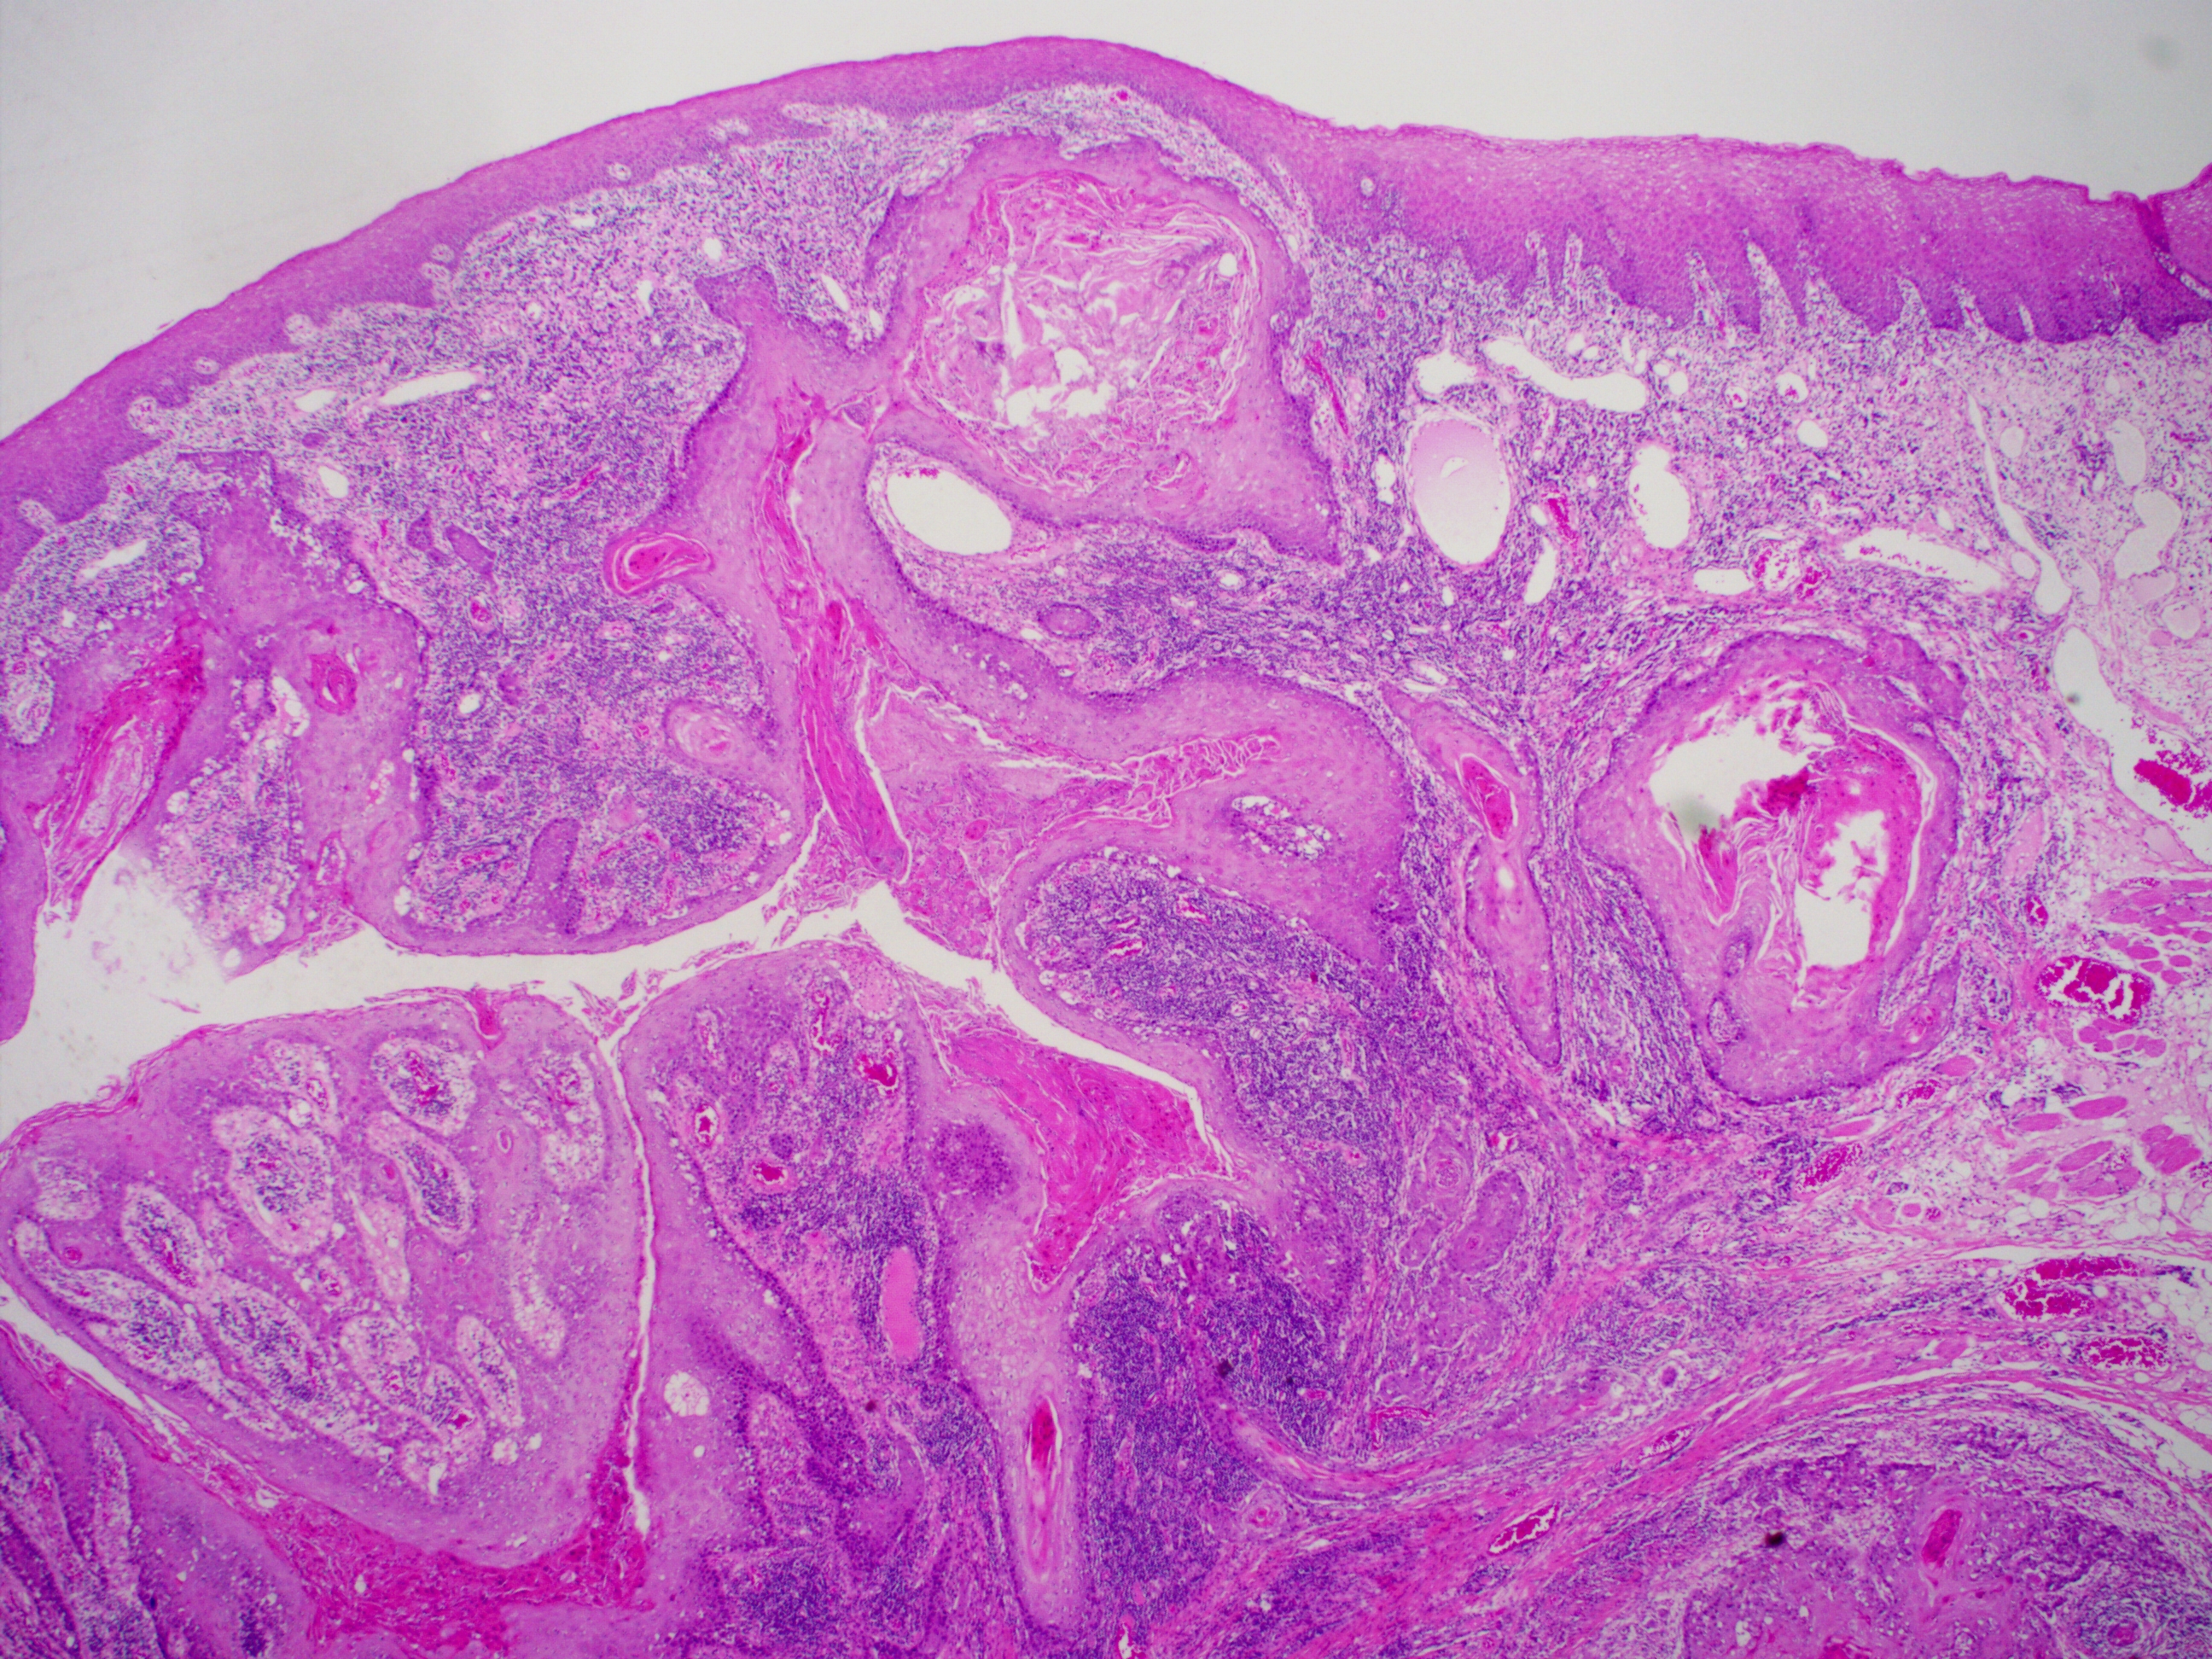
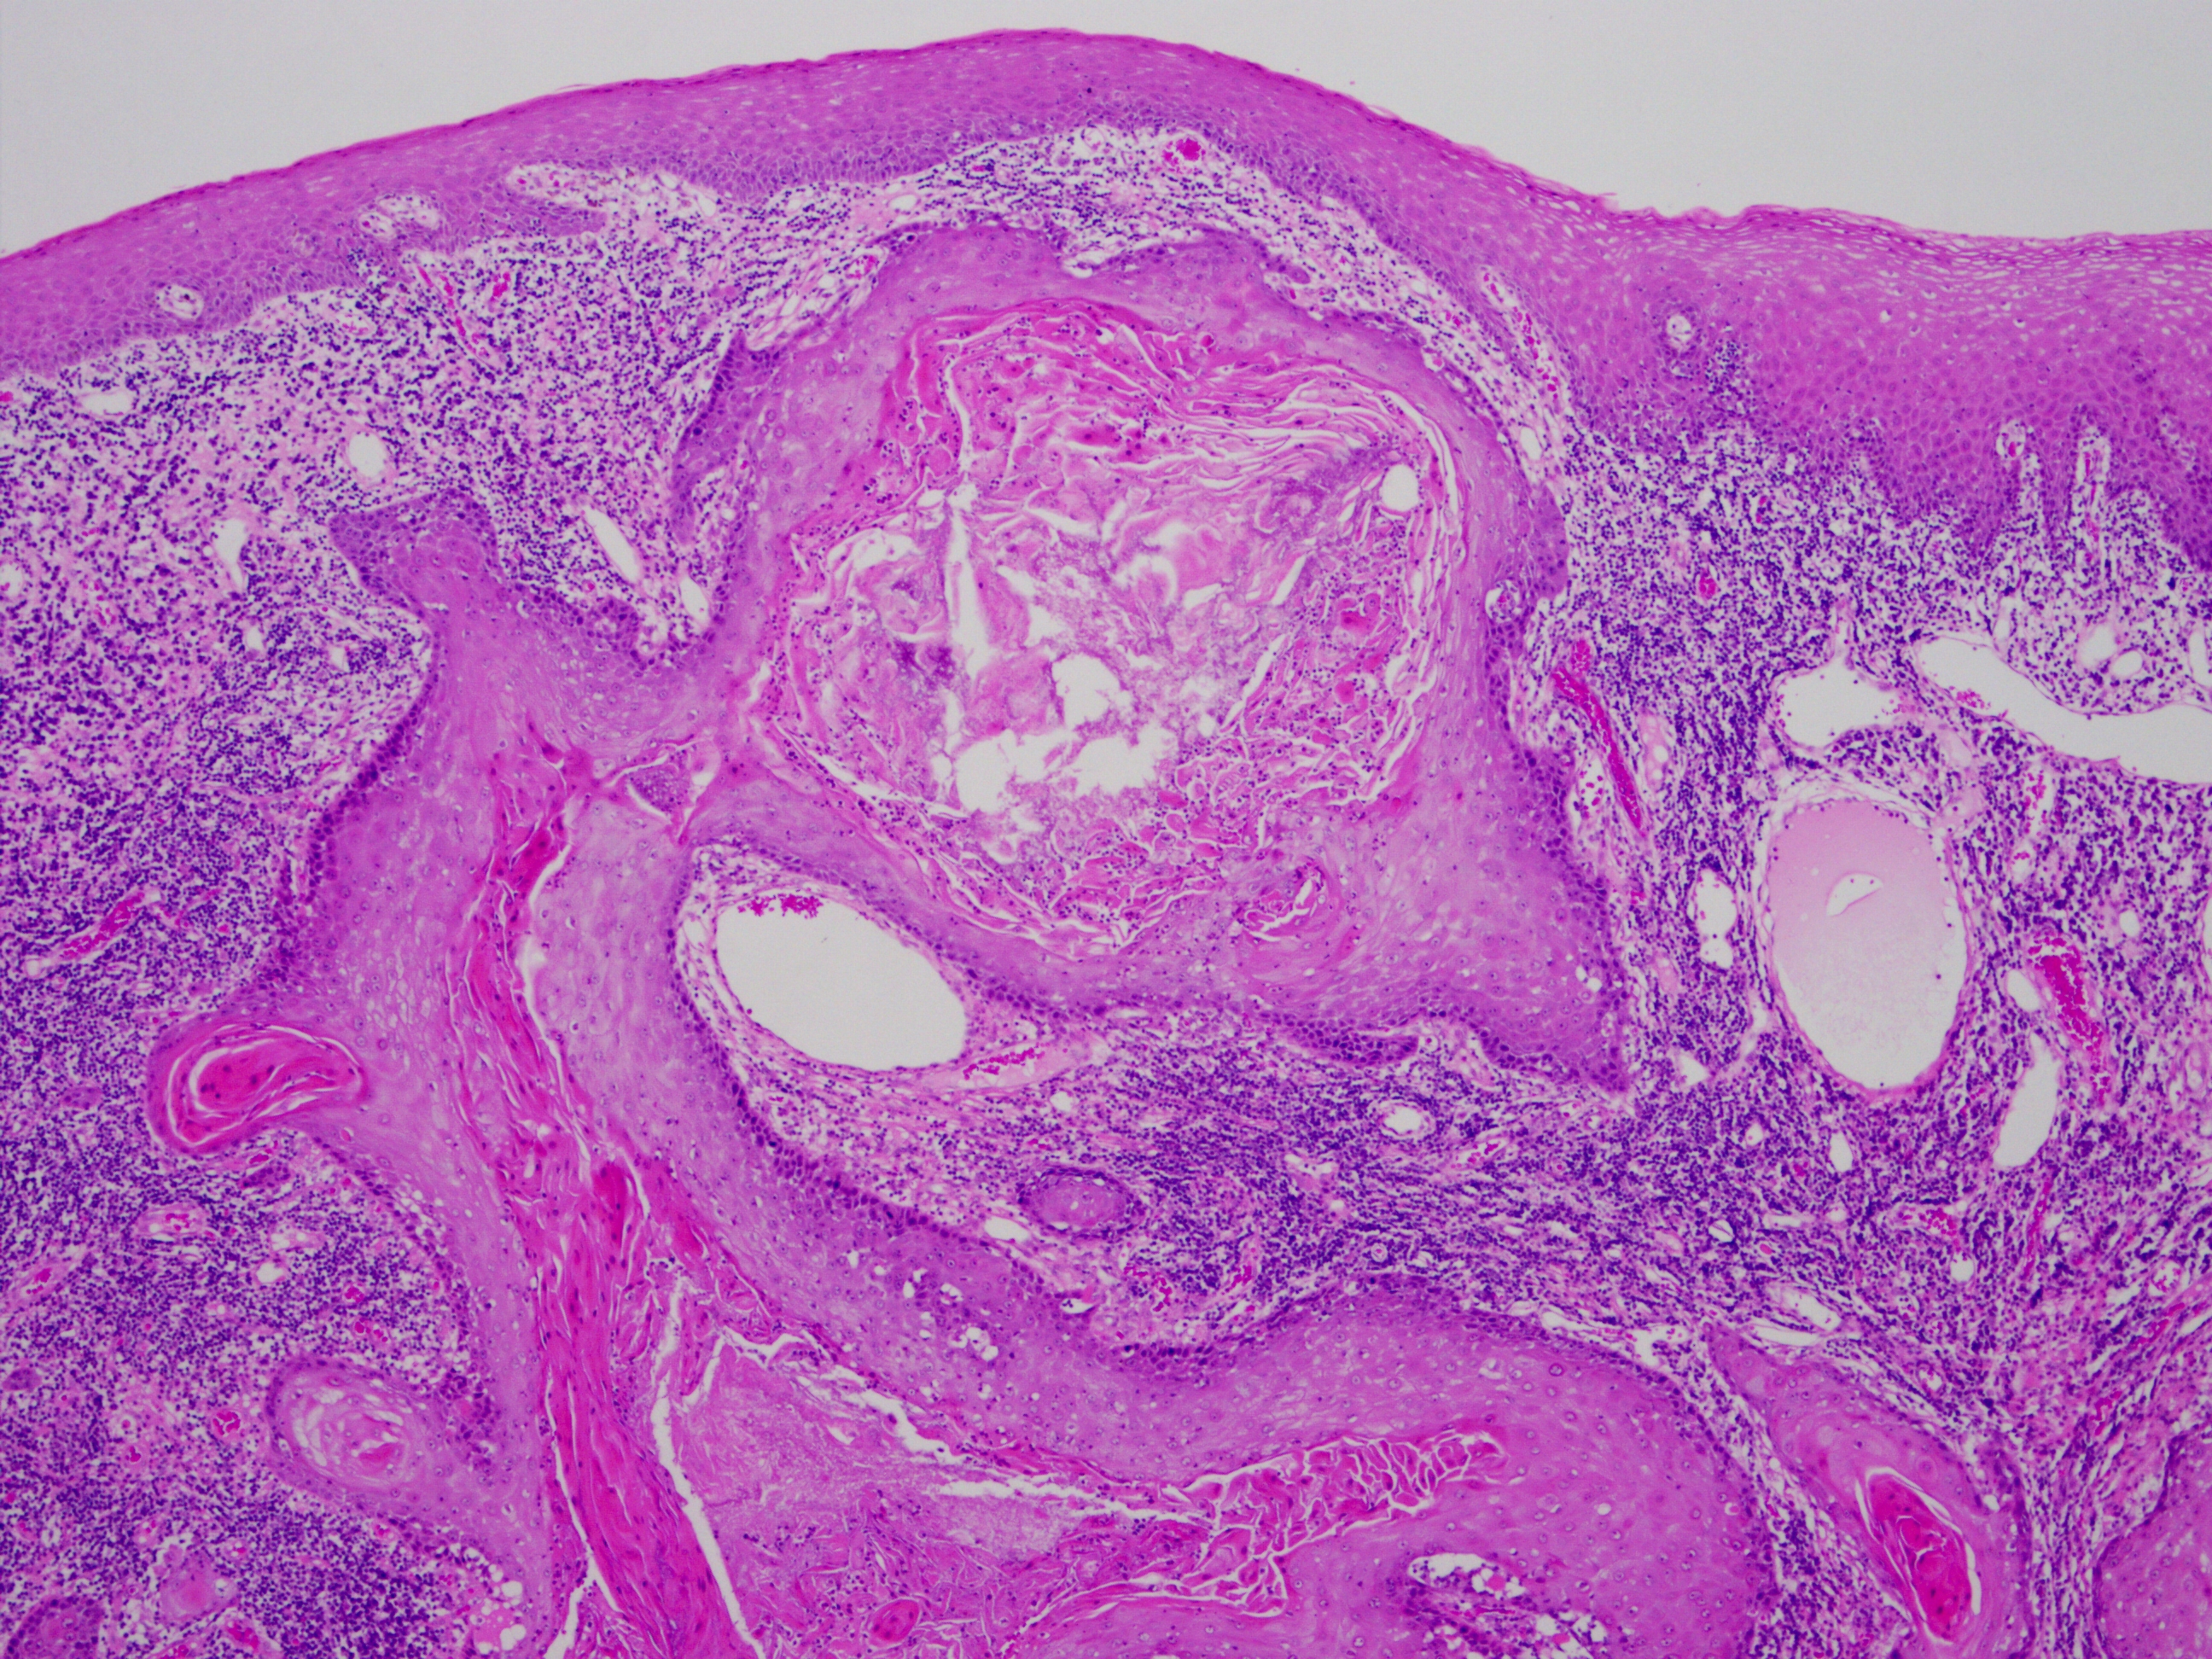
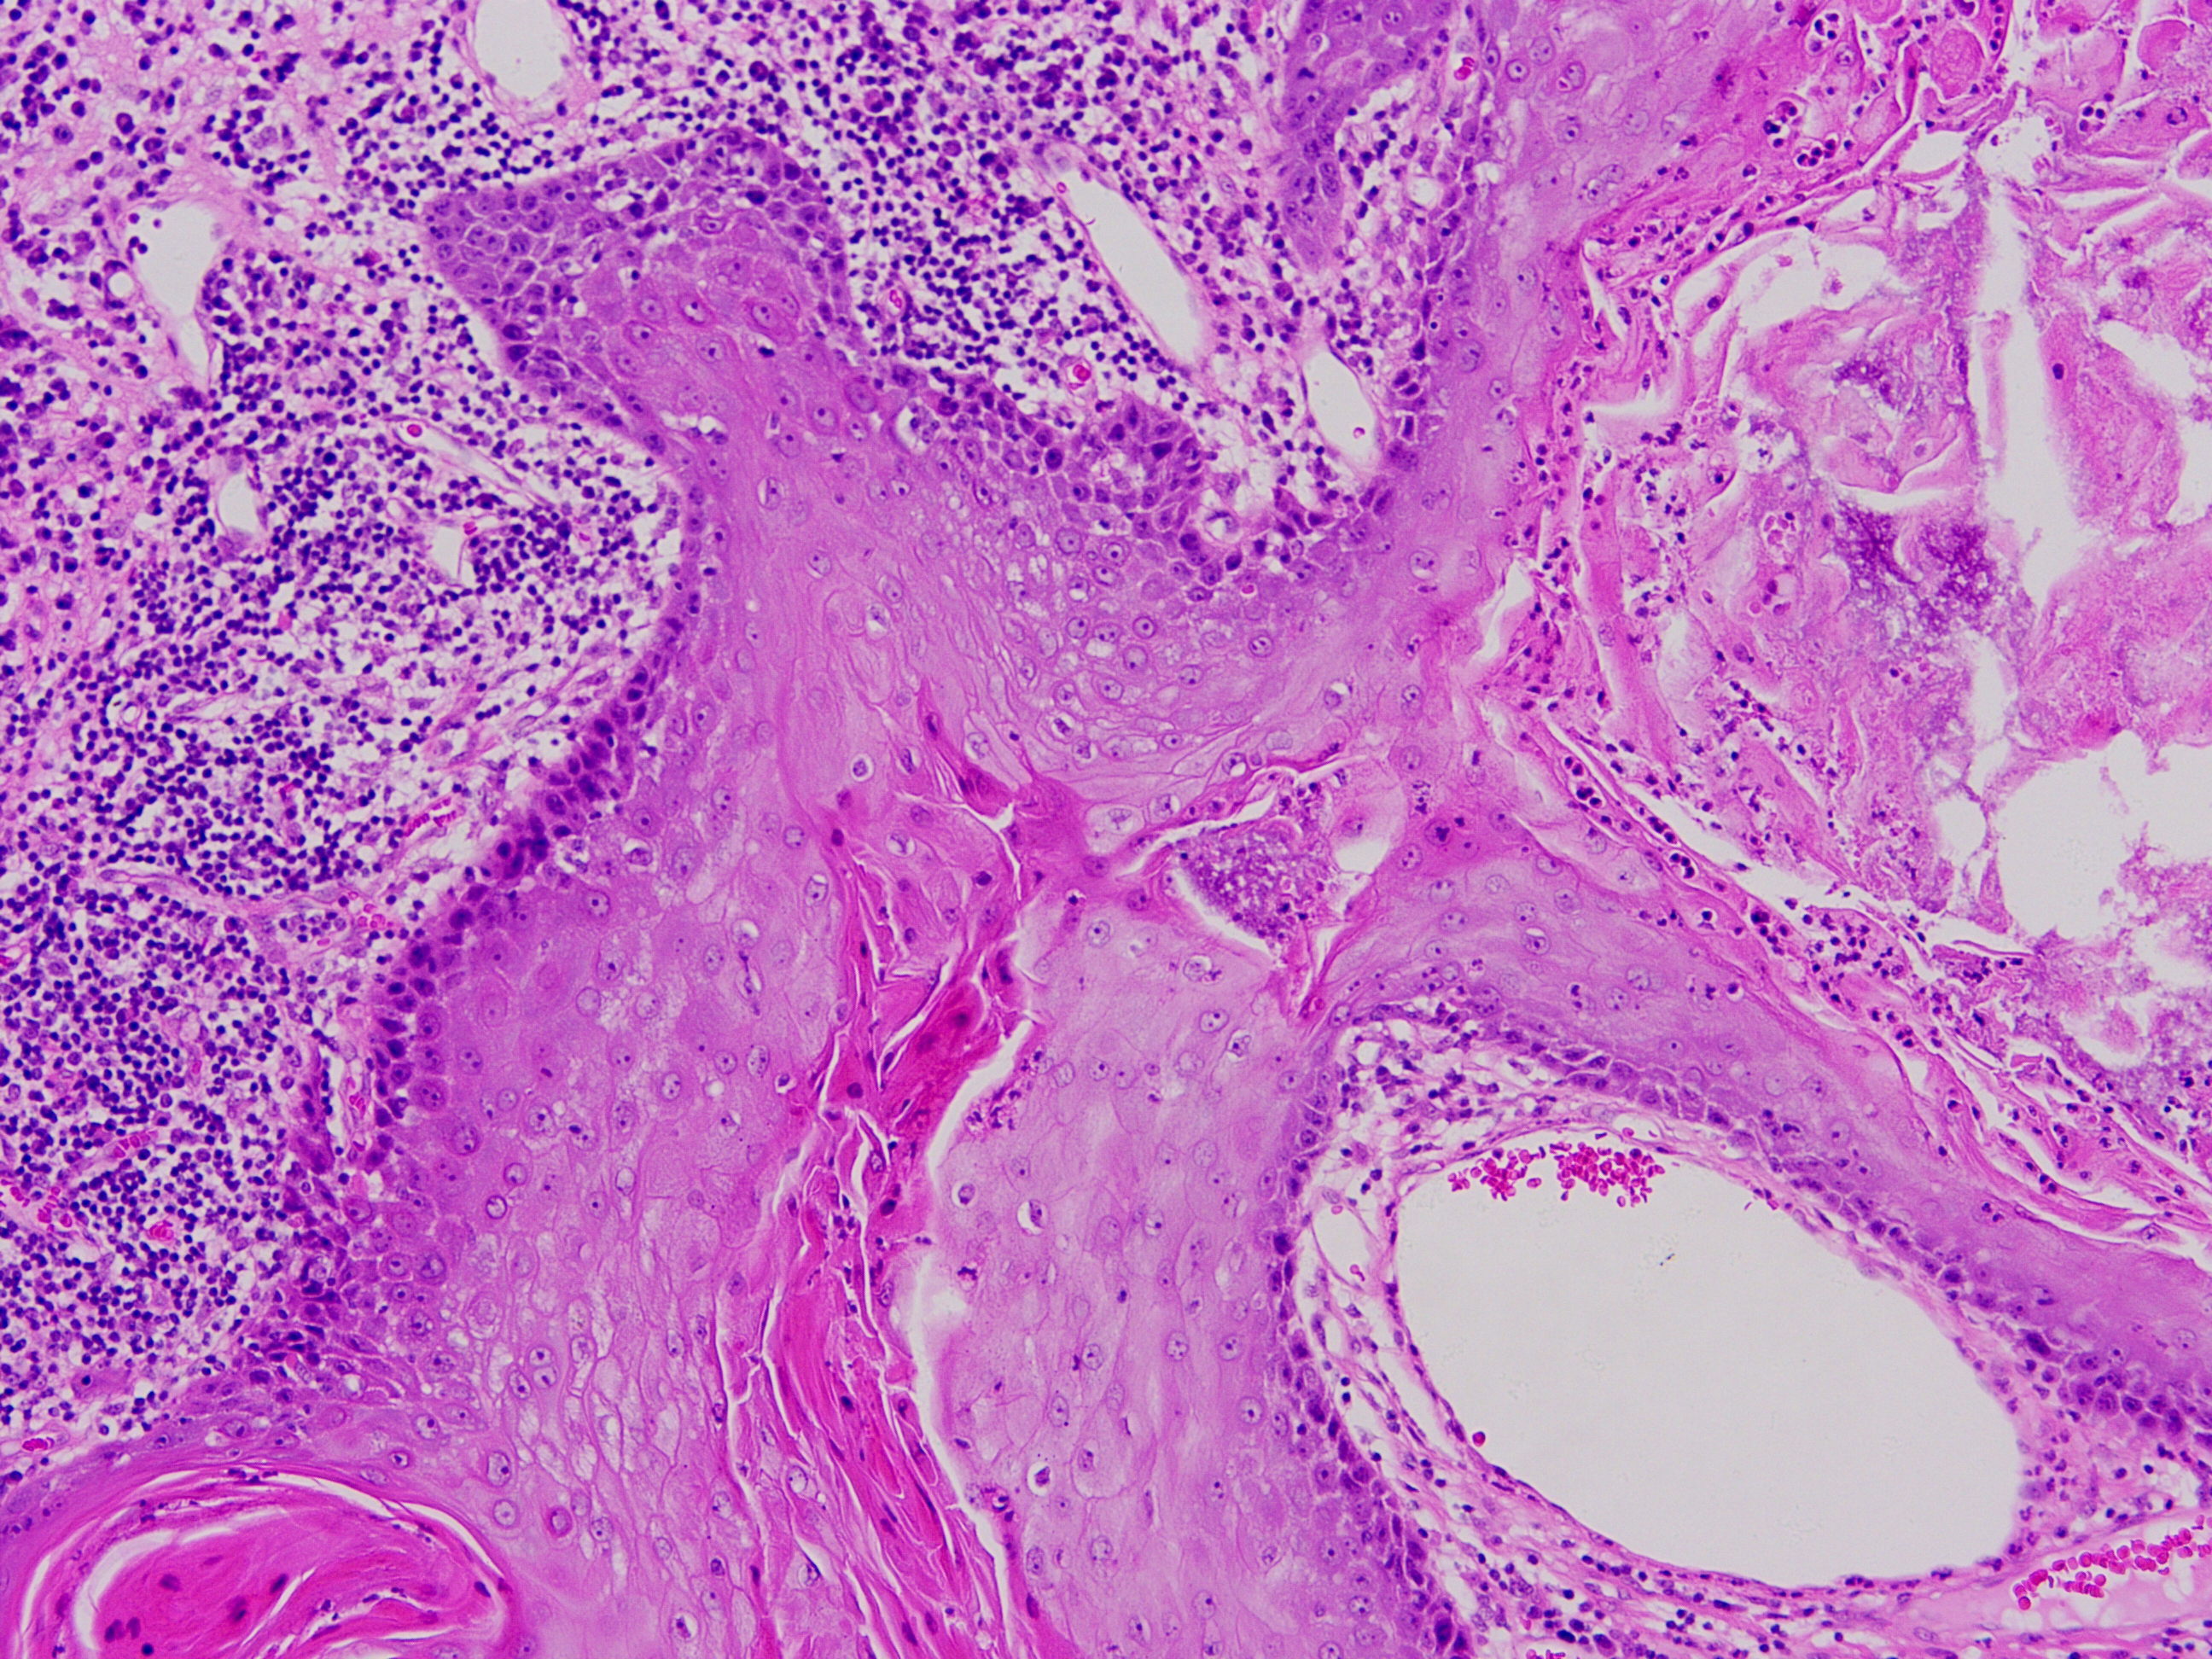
Three views of one area at total magnifications of 20×, 40× and 100×, in that order: a lesion removed from the buccal mucosa, stained with H&E, showing the tumor.
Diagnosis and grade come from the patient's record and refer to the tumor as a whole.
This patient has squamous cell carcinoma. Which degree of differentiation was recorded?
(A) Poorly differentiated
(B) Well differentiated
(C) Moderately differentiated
Moderately differentiated (option C).